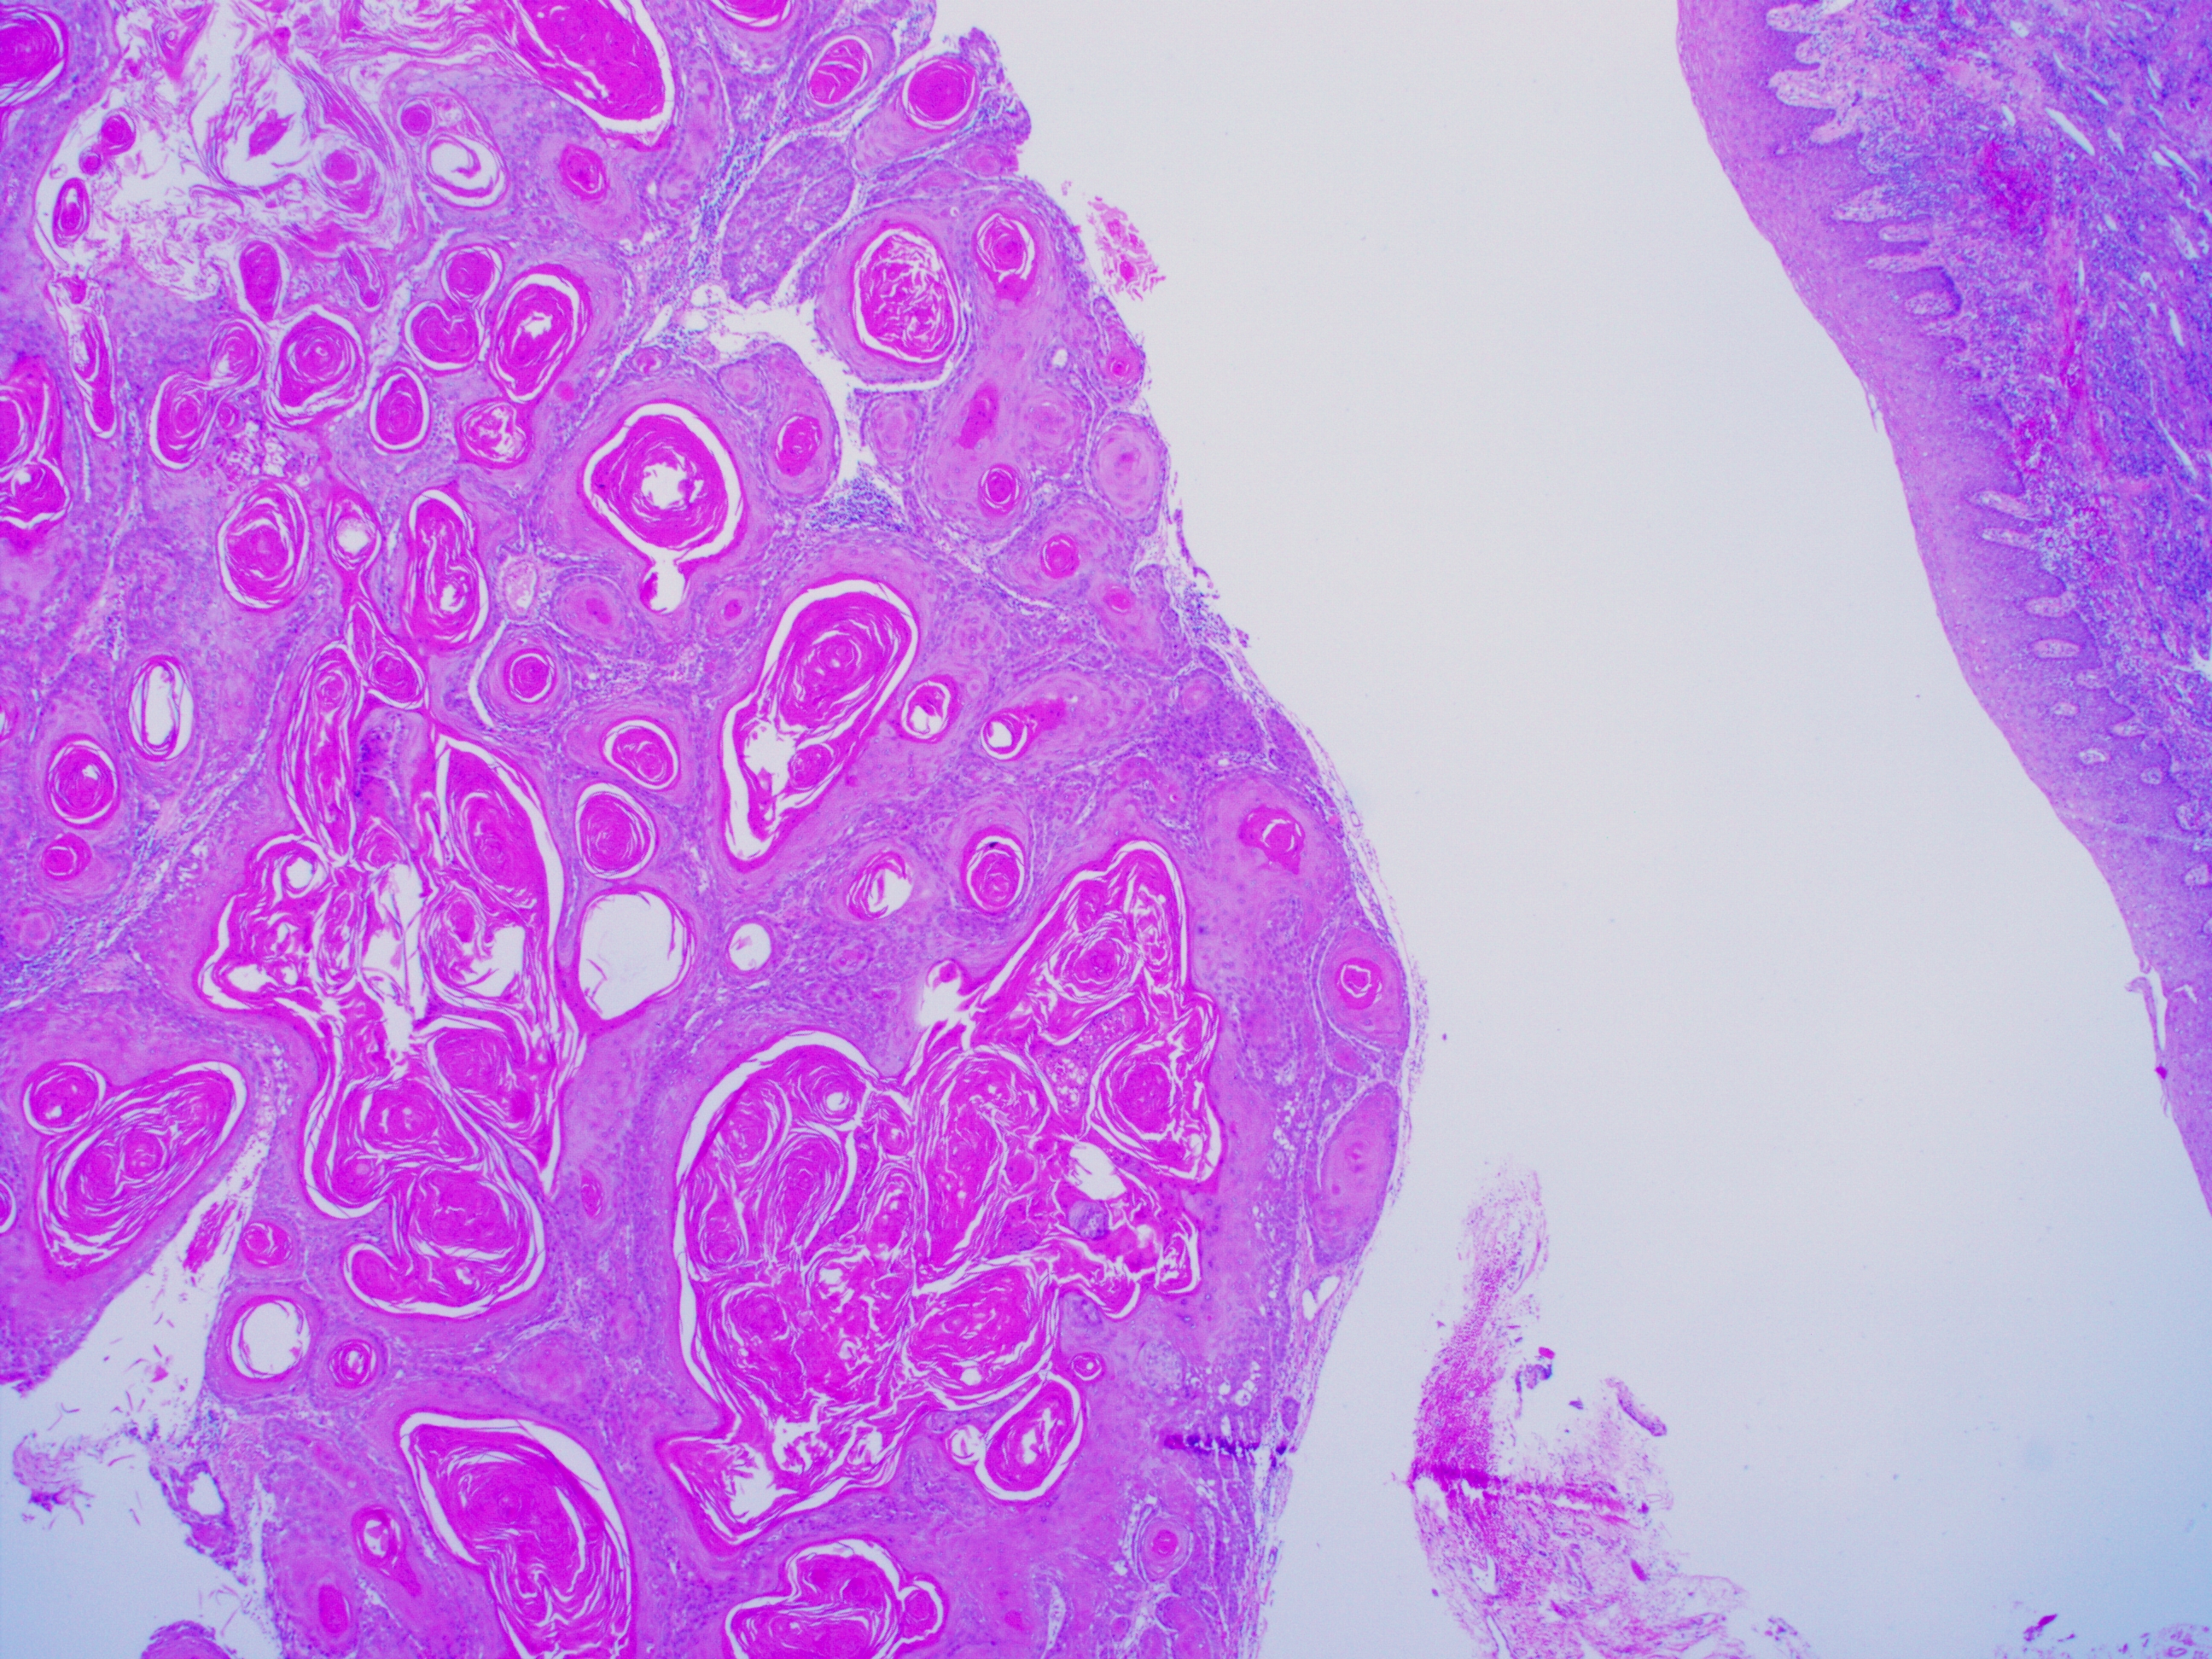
View 1: 2x objective.
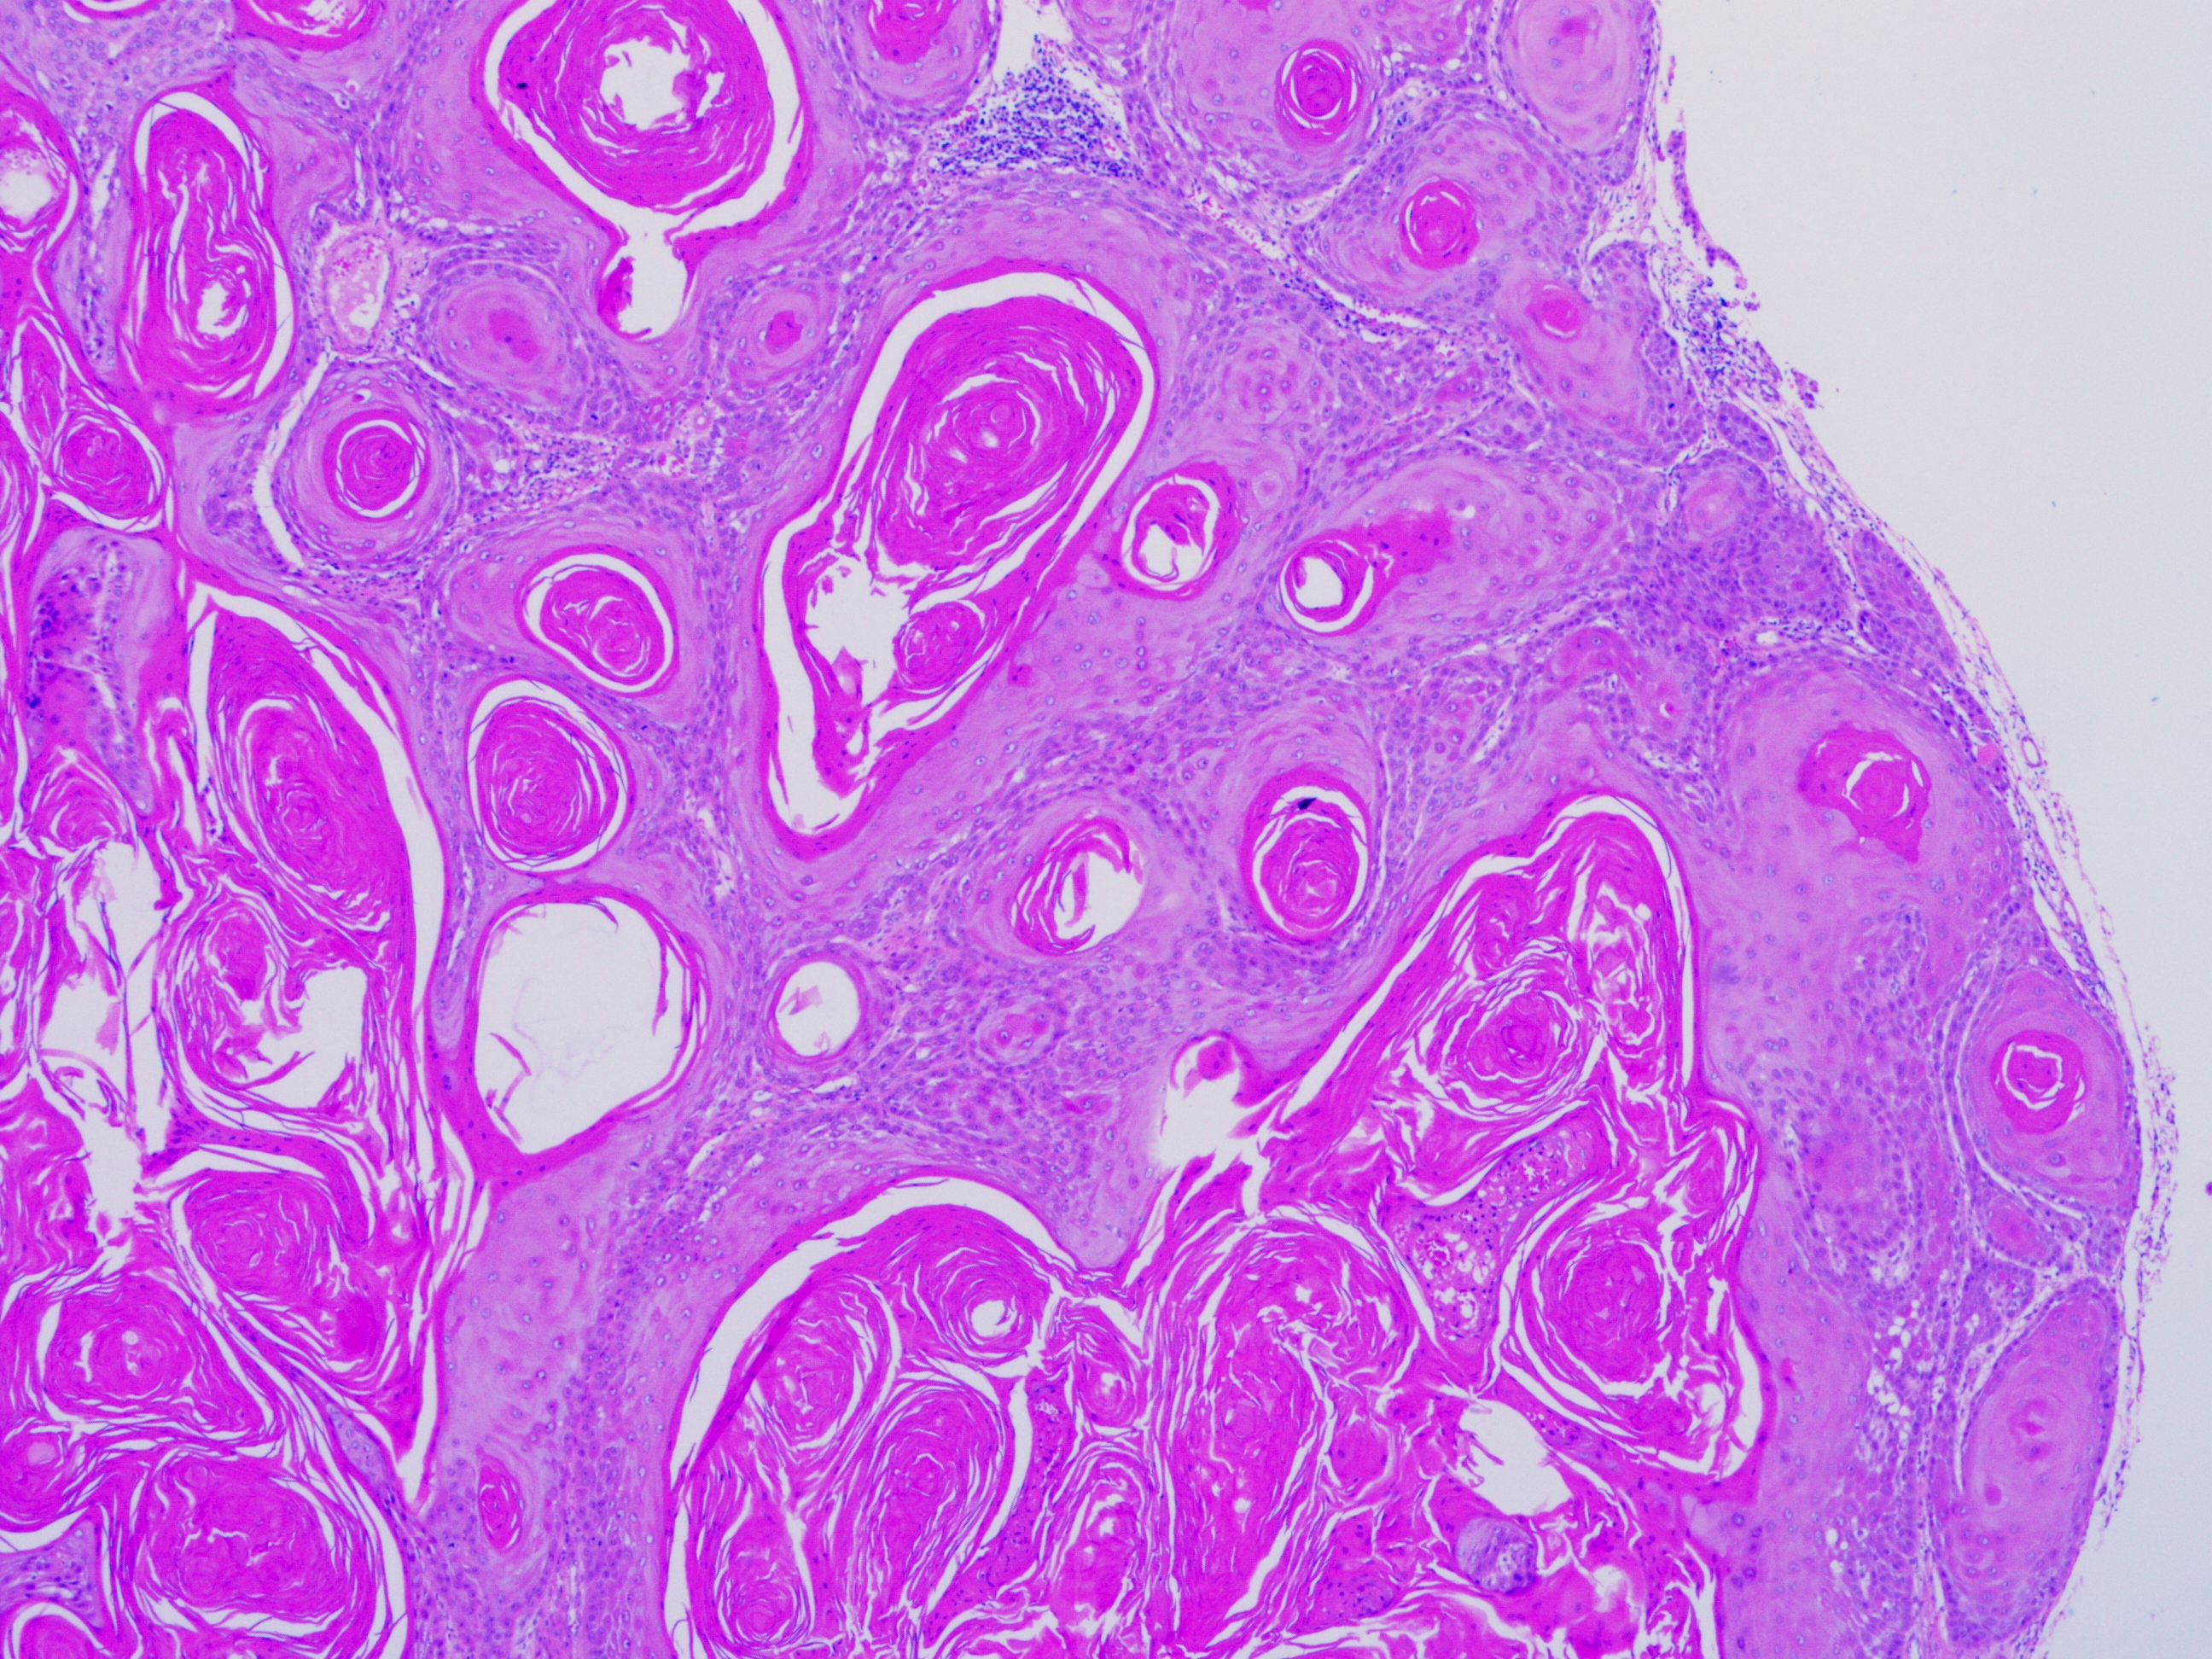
View 2: 4x objective.
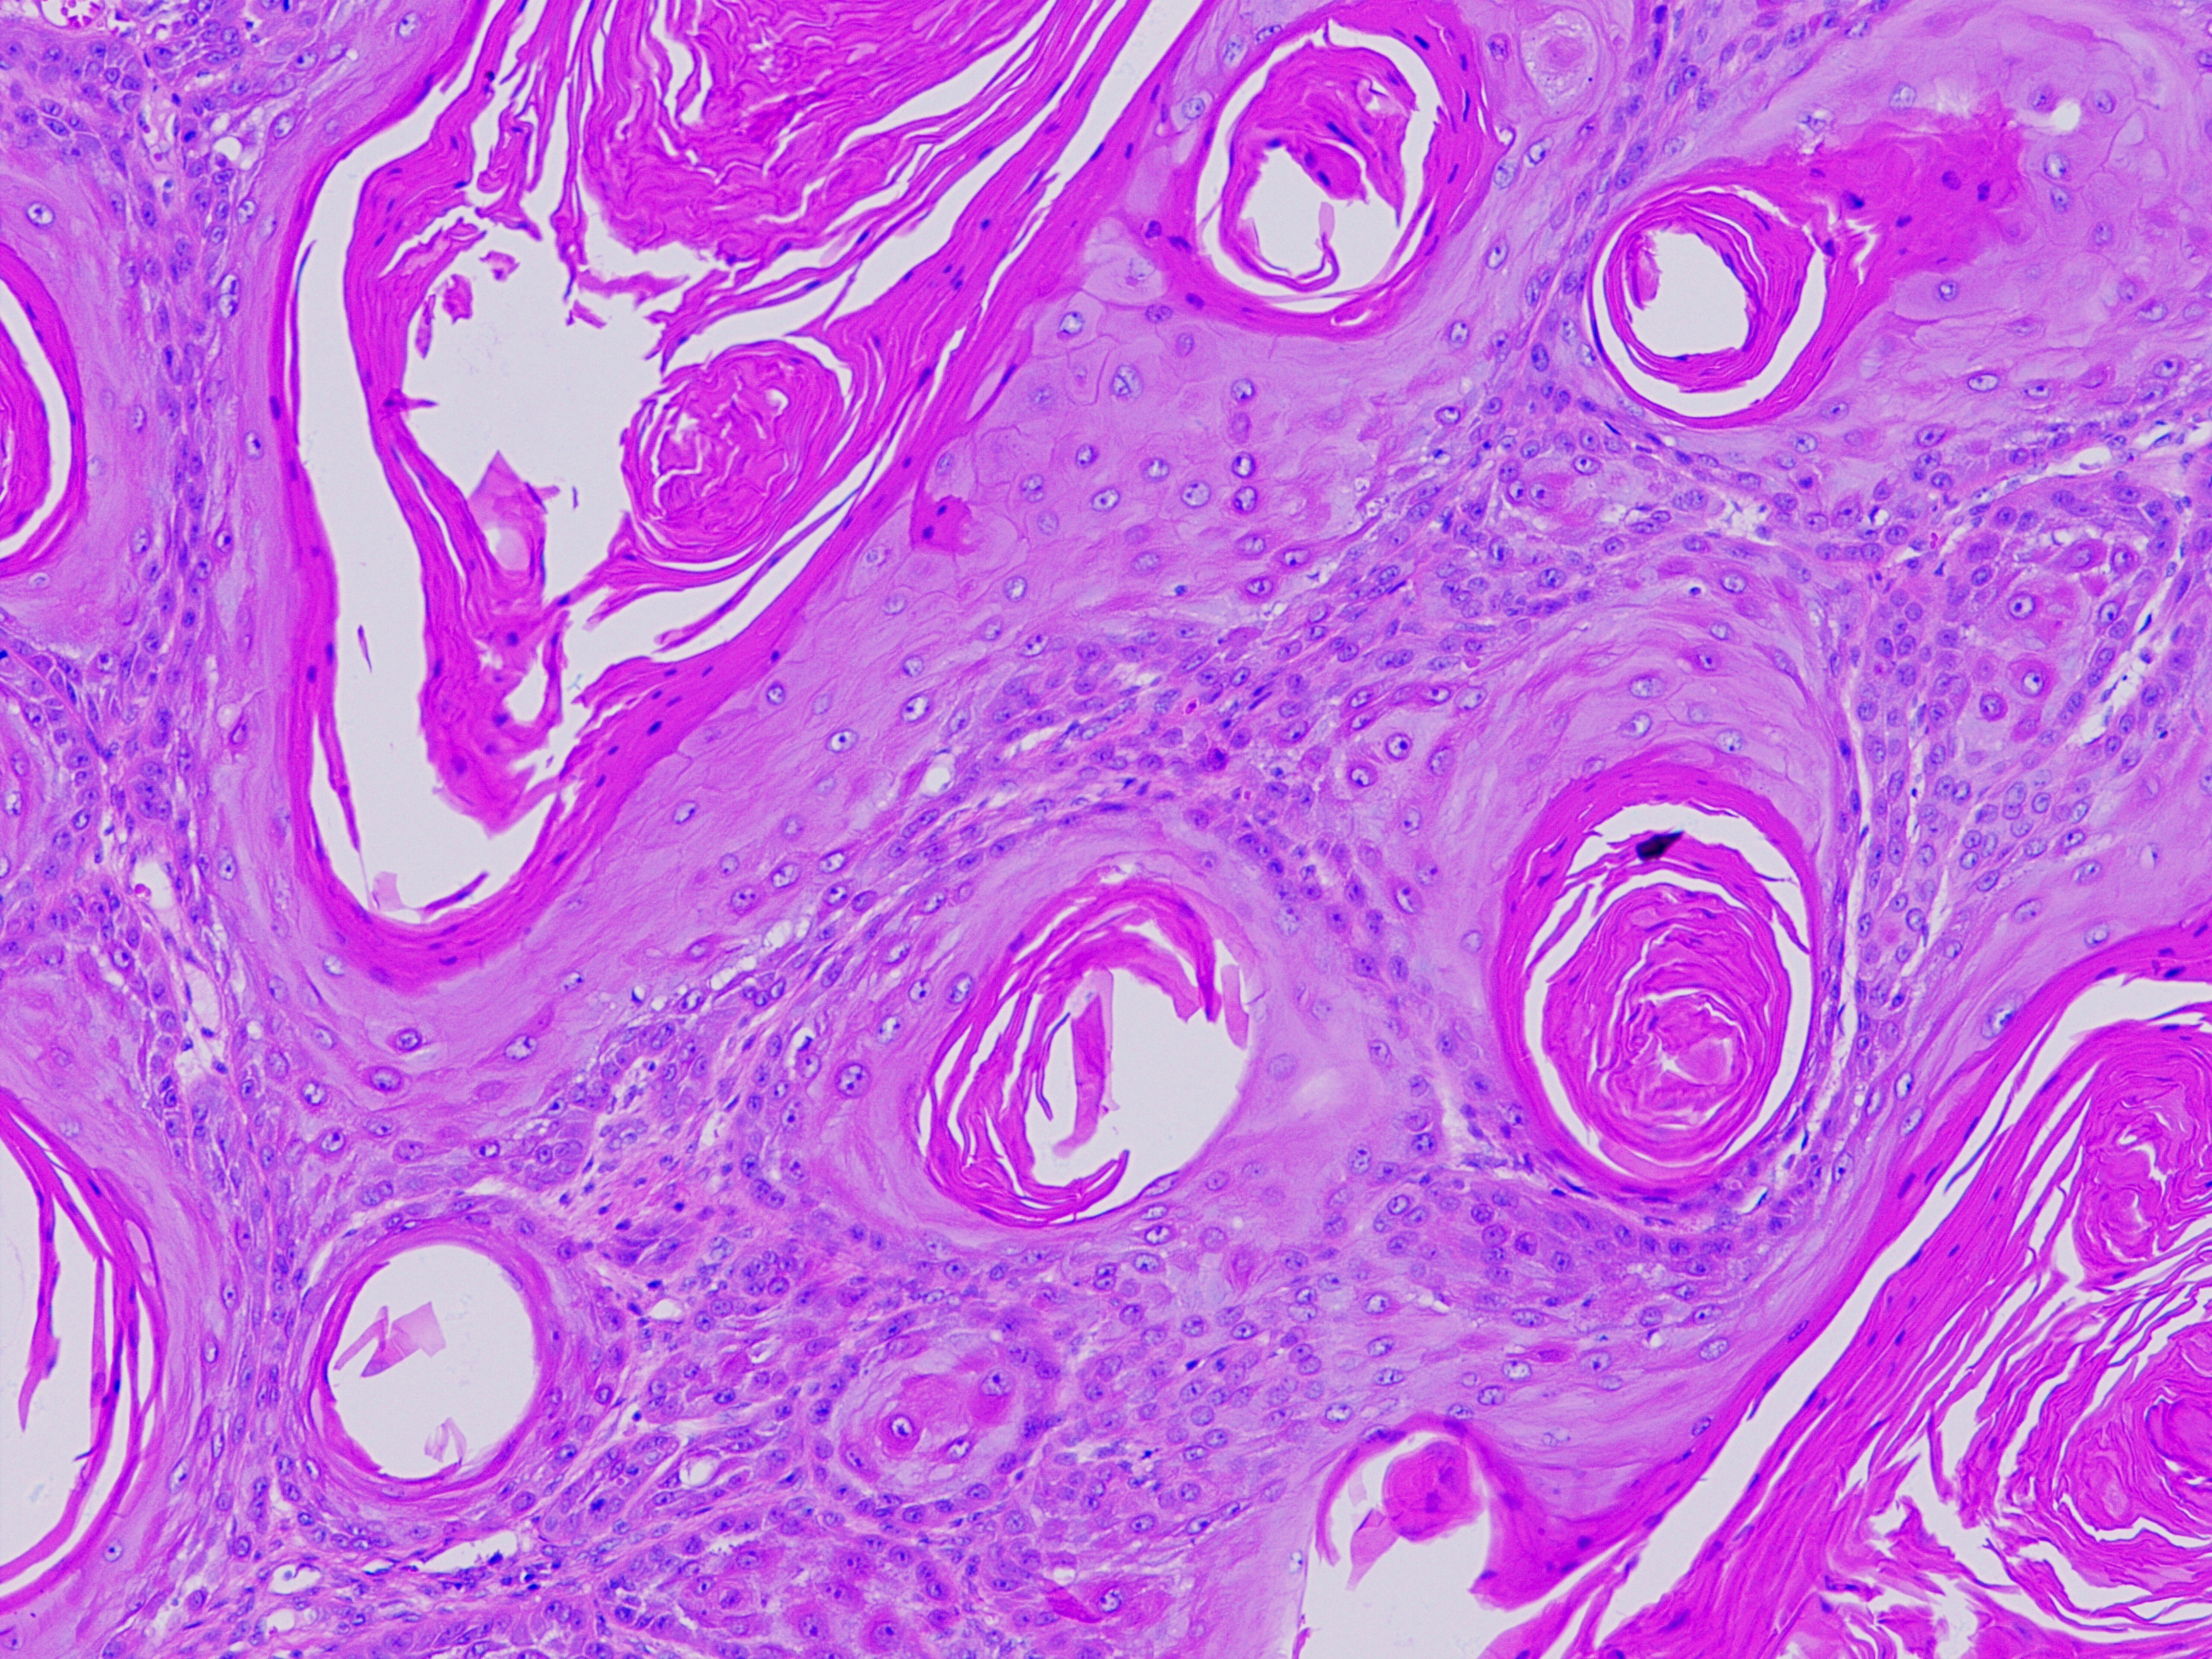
View 3: 10x objective.
Hematoxylin and eosin section from the gingiva or jaw, with the tumor photographed through the microscope.
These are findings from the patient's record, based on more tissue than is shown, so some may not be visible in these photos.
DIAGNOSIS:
Oral squamous cell carcinoma, well differentiated.
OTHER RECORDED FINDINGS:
The record shows no perineural invasion, vascular invasion or lymph node metastasis. The surgical margin was negative.